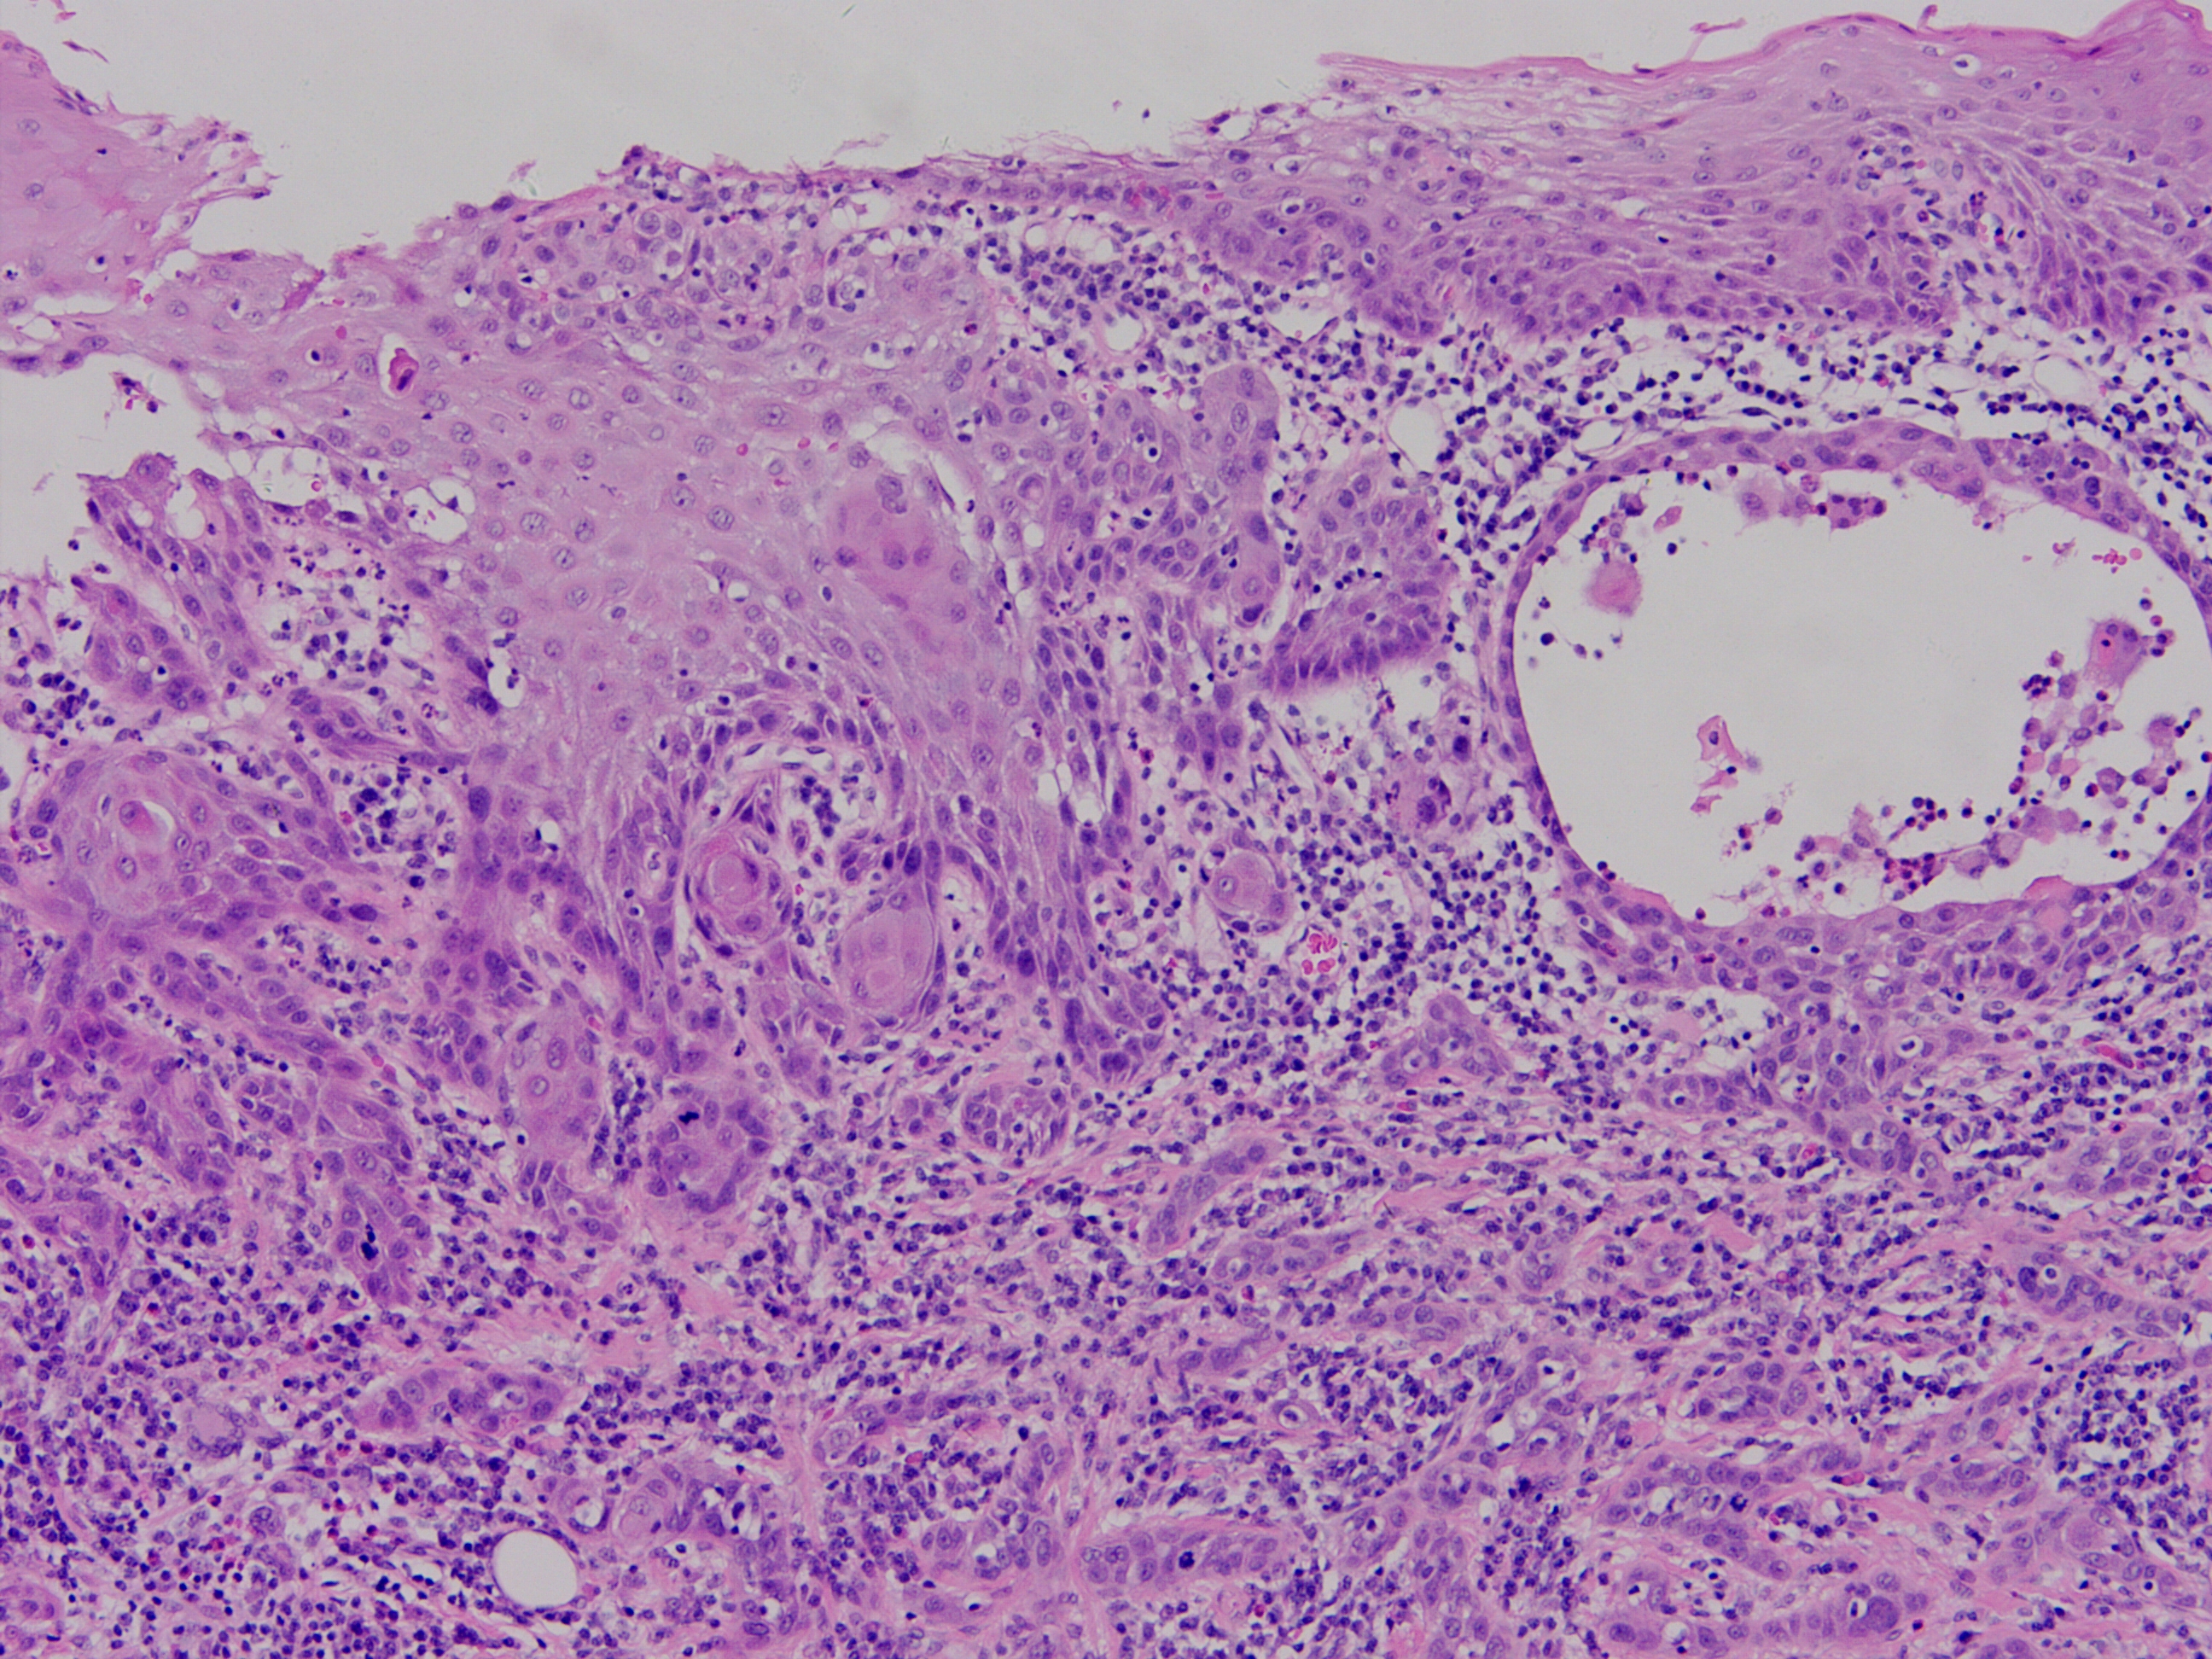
(H&E, 10× objective)
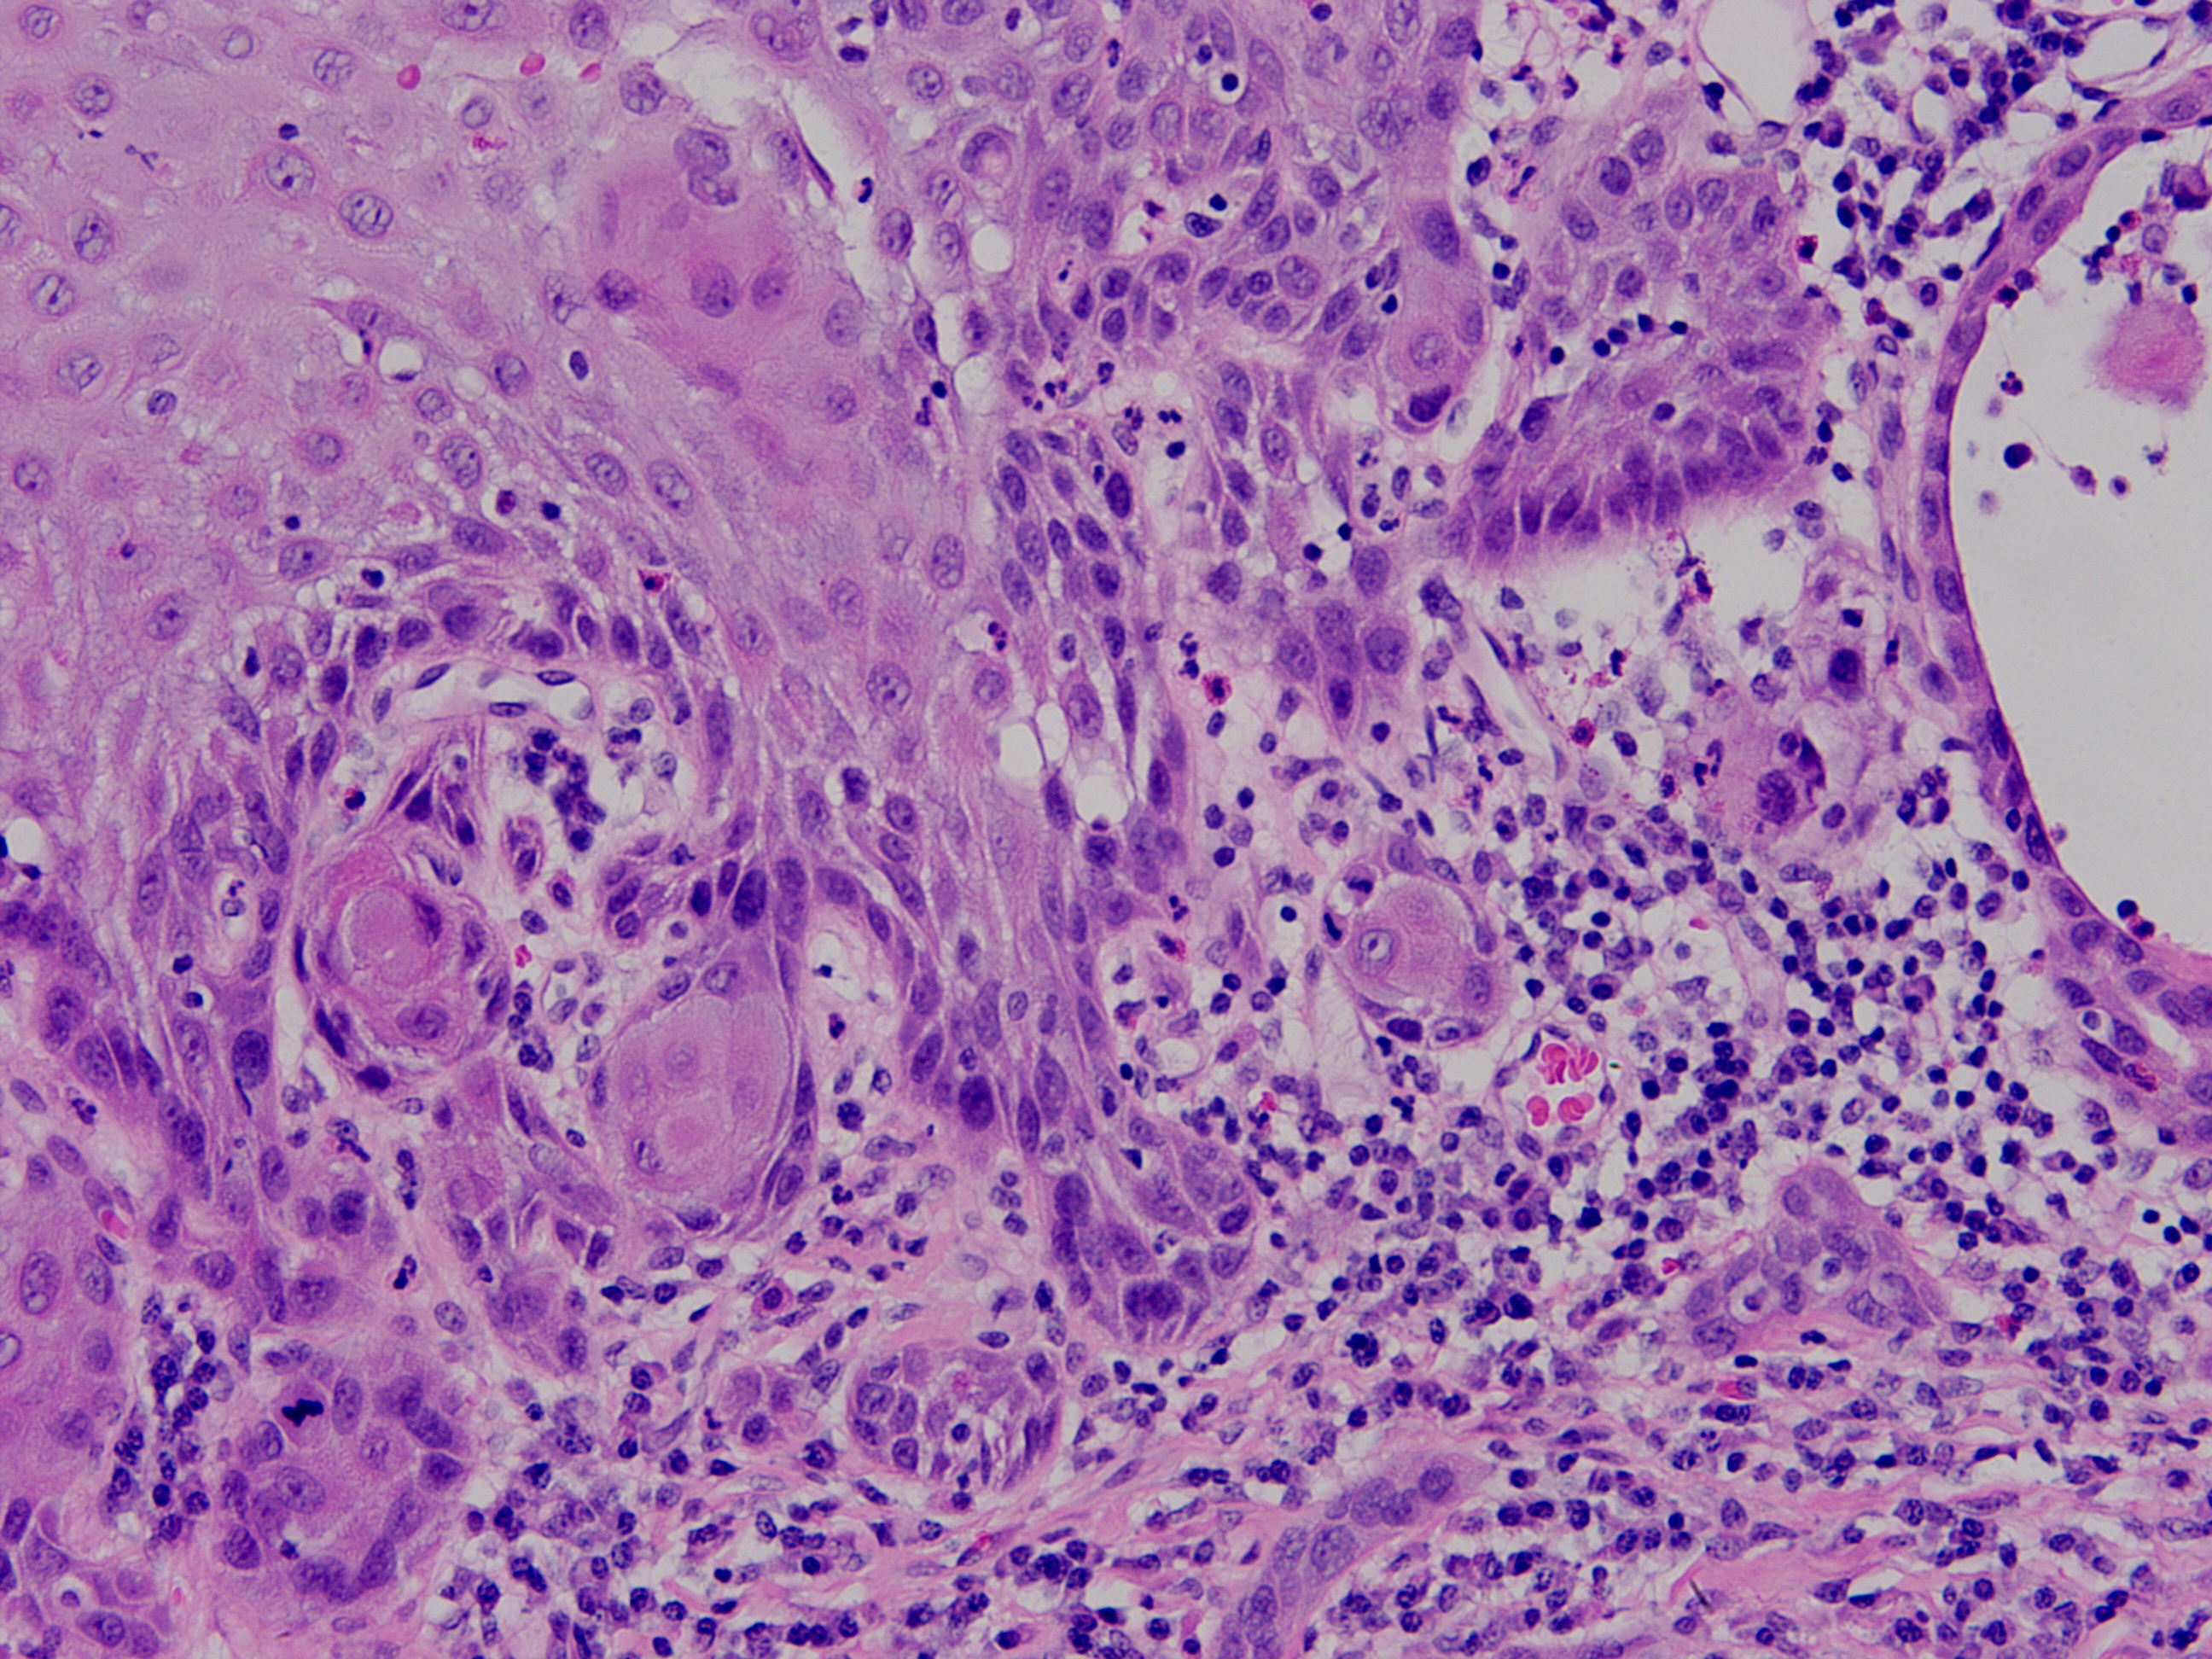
(H&E, 20× objective)
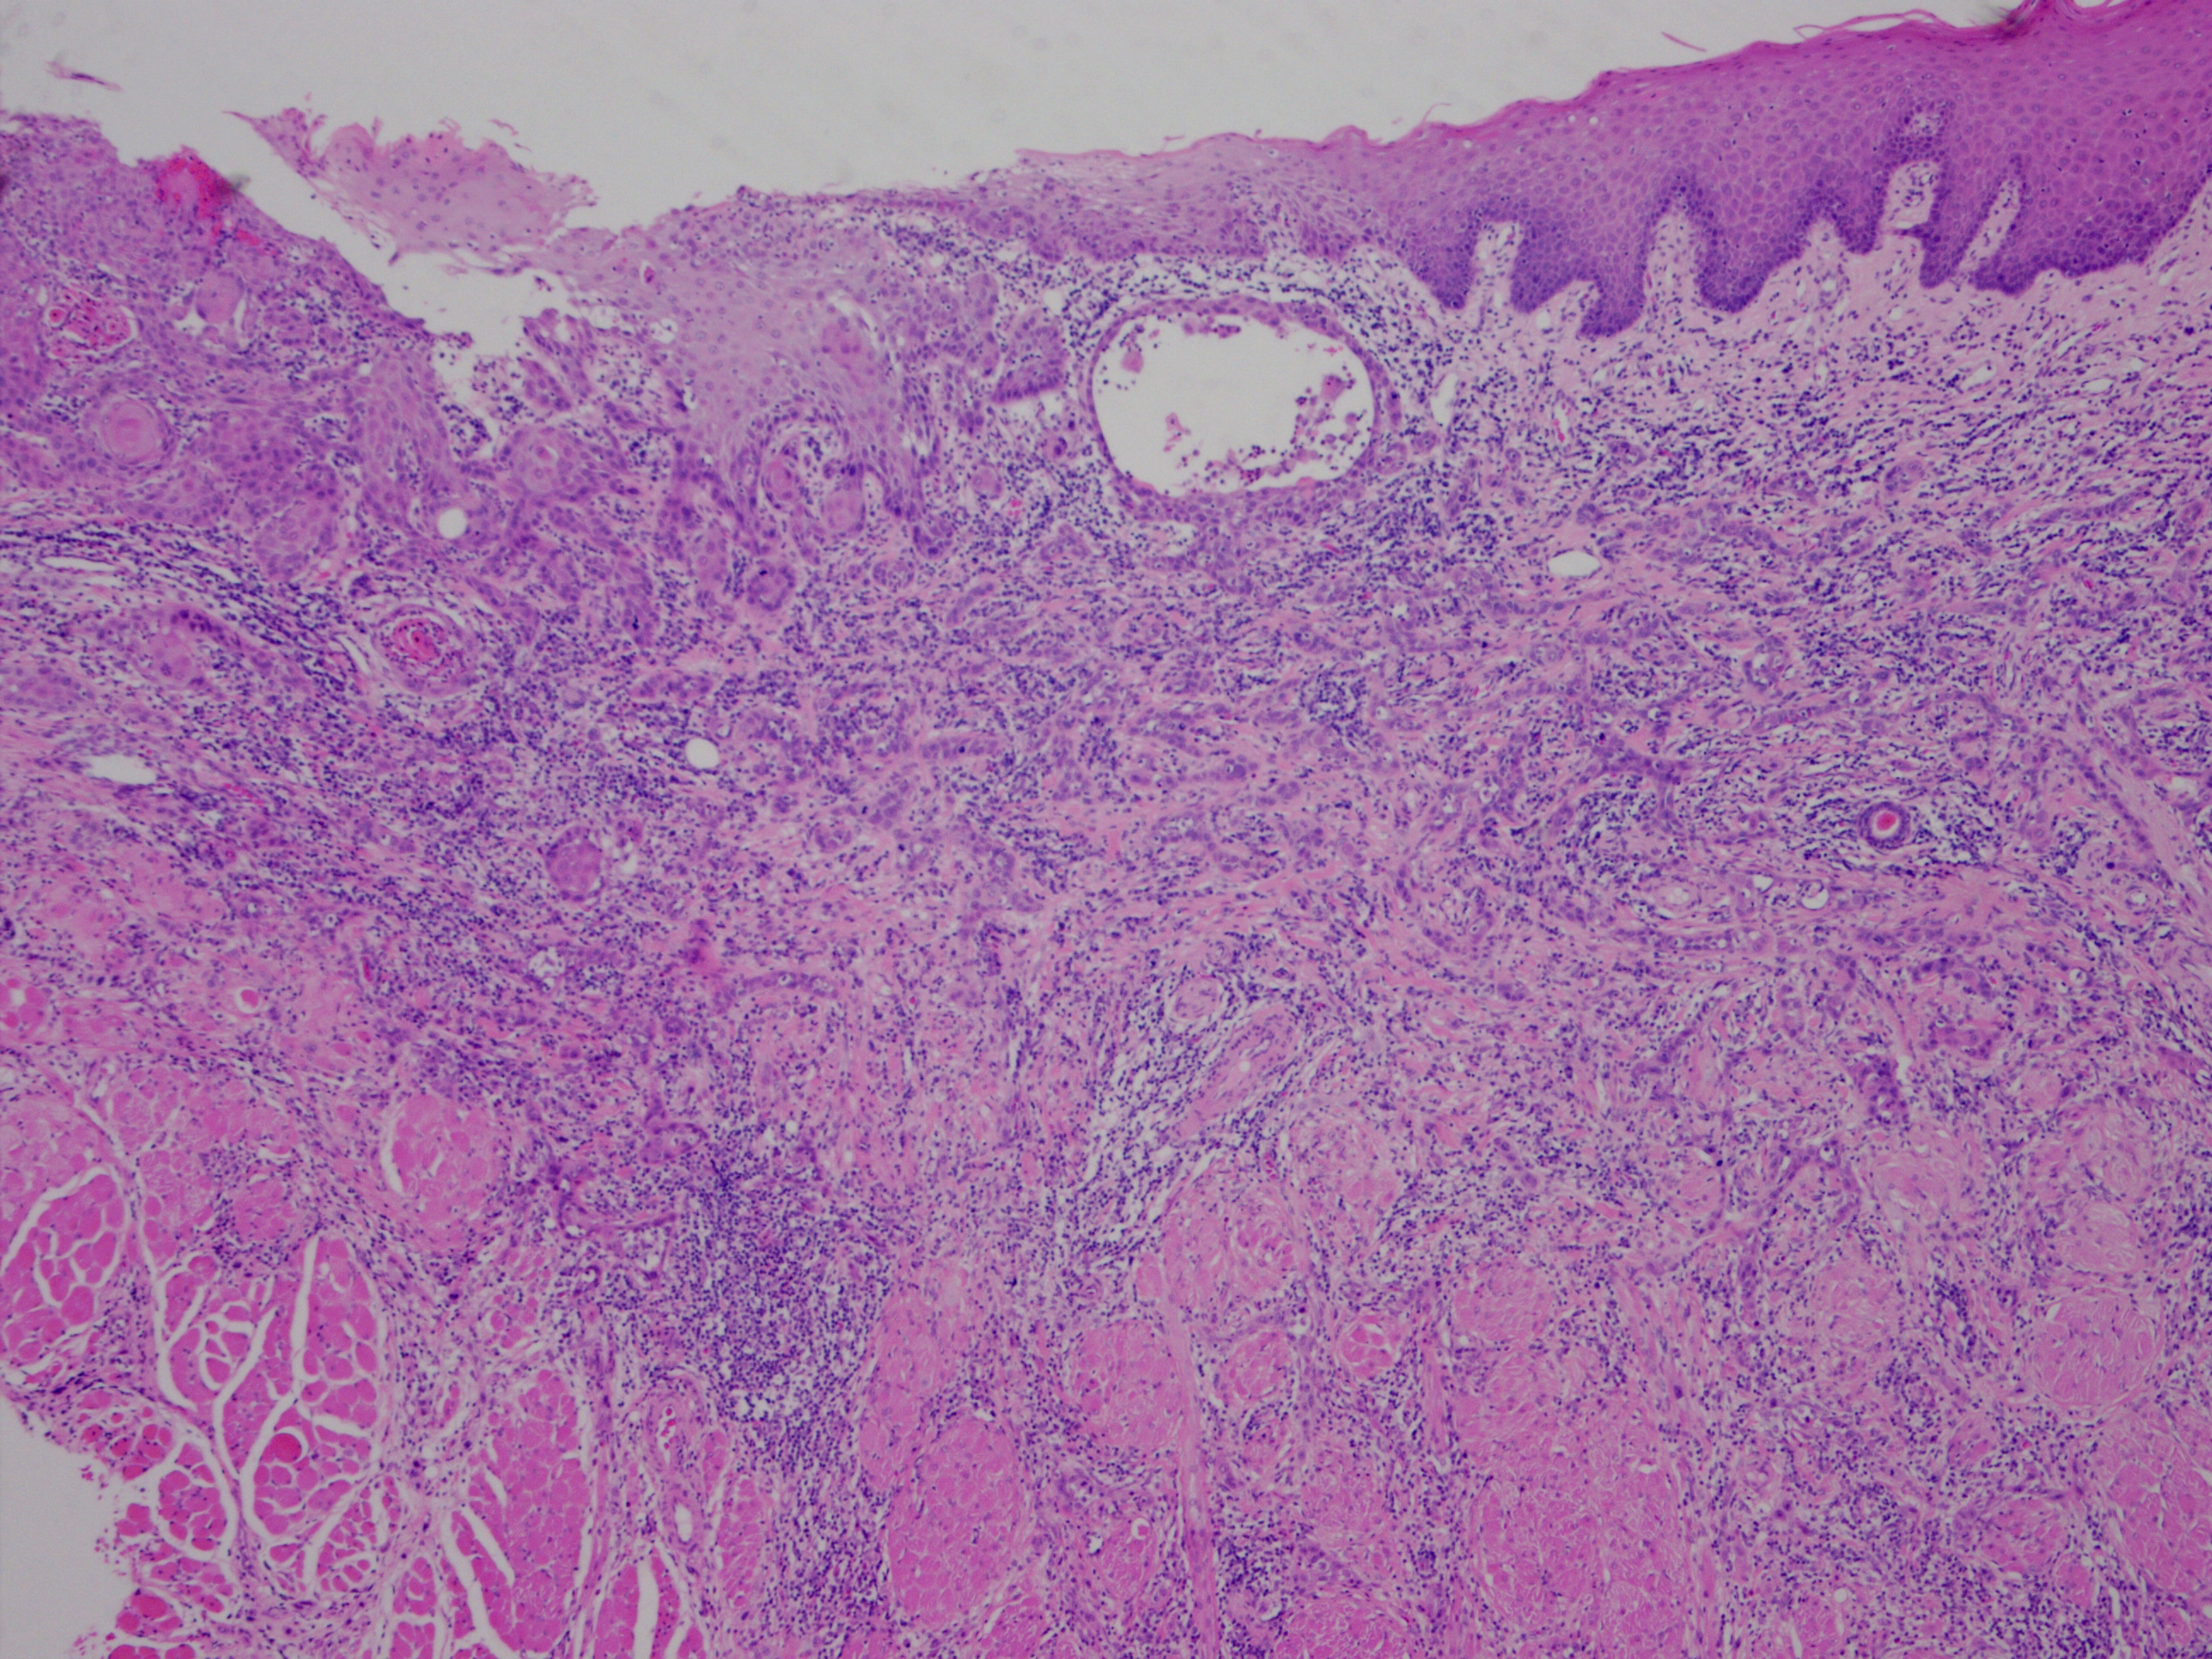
(H&E, 4× objective)
Hematoxylin and eosin section from the tongue, with the tumor photographed through the microscope.
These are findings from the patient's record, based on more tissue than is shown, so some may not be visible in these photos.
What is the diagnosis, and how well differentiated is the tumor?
Squamous cell carcinoma, moderately differentiated.
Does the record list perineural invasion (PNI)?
No.
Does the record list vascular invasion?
No.
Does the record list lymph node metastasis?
No.
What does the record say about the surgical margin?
Negative.